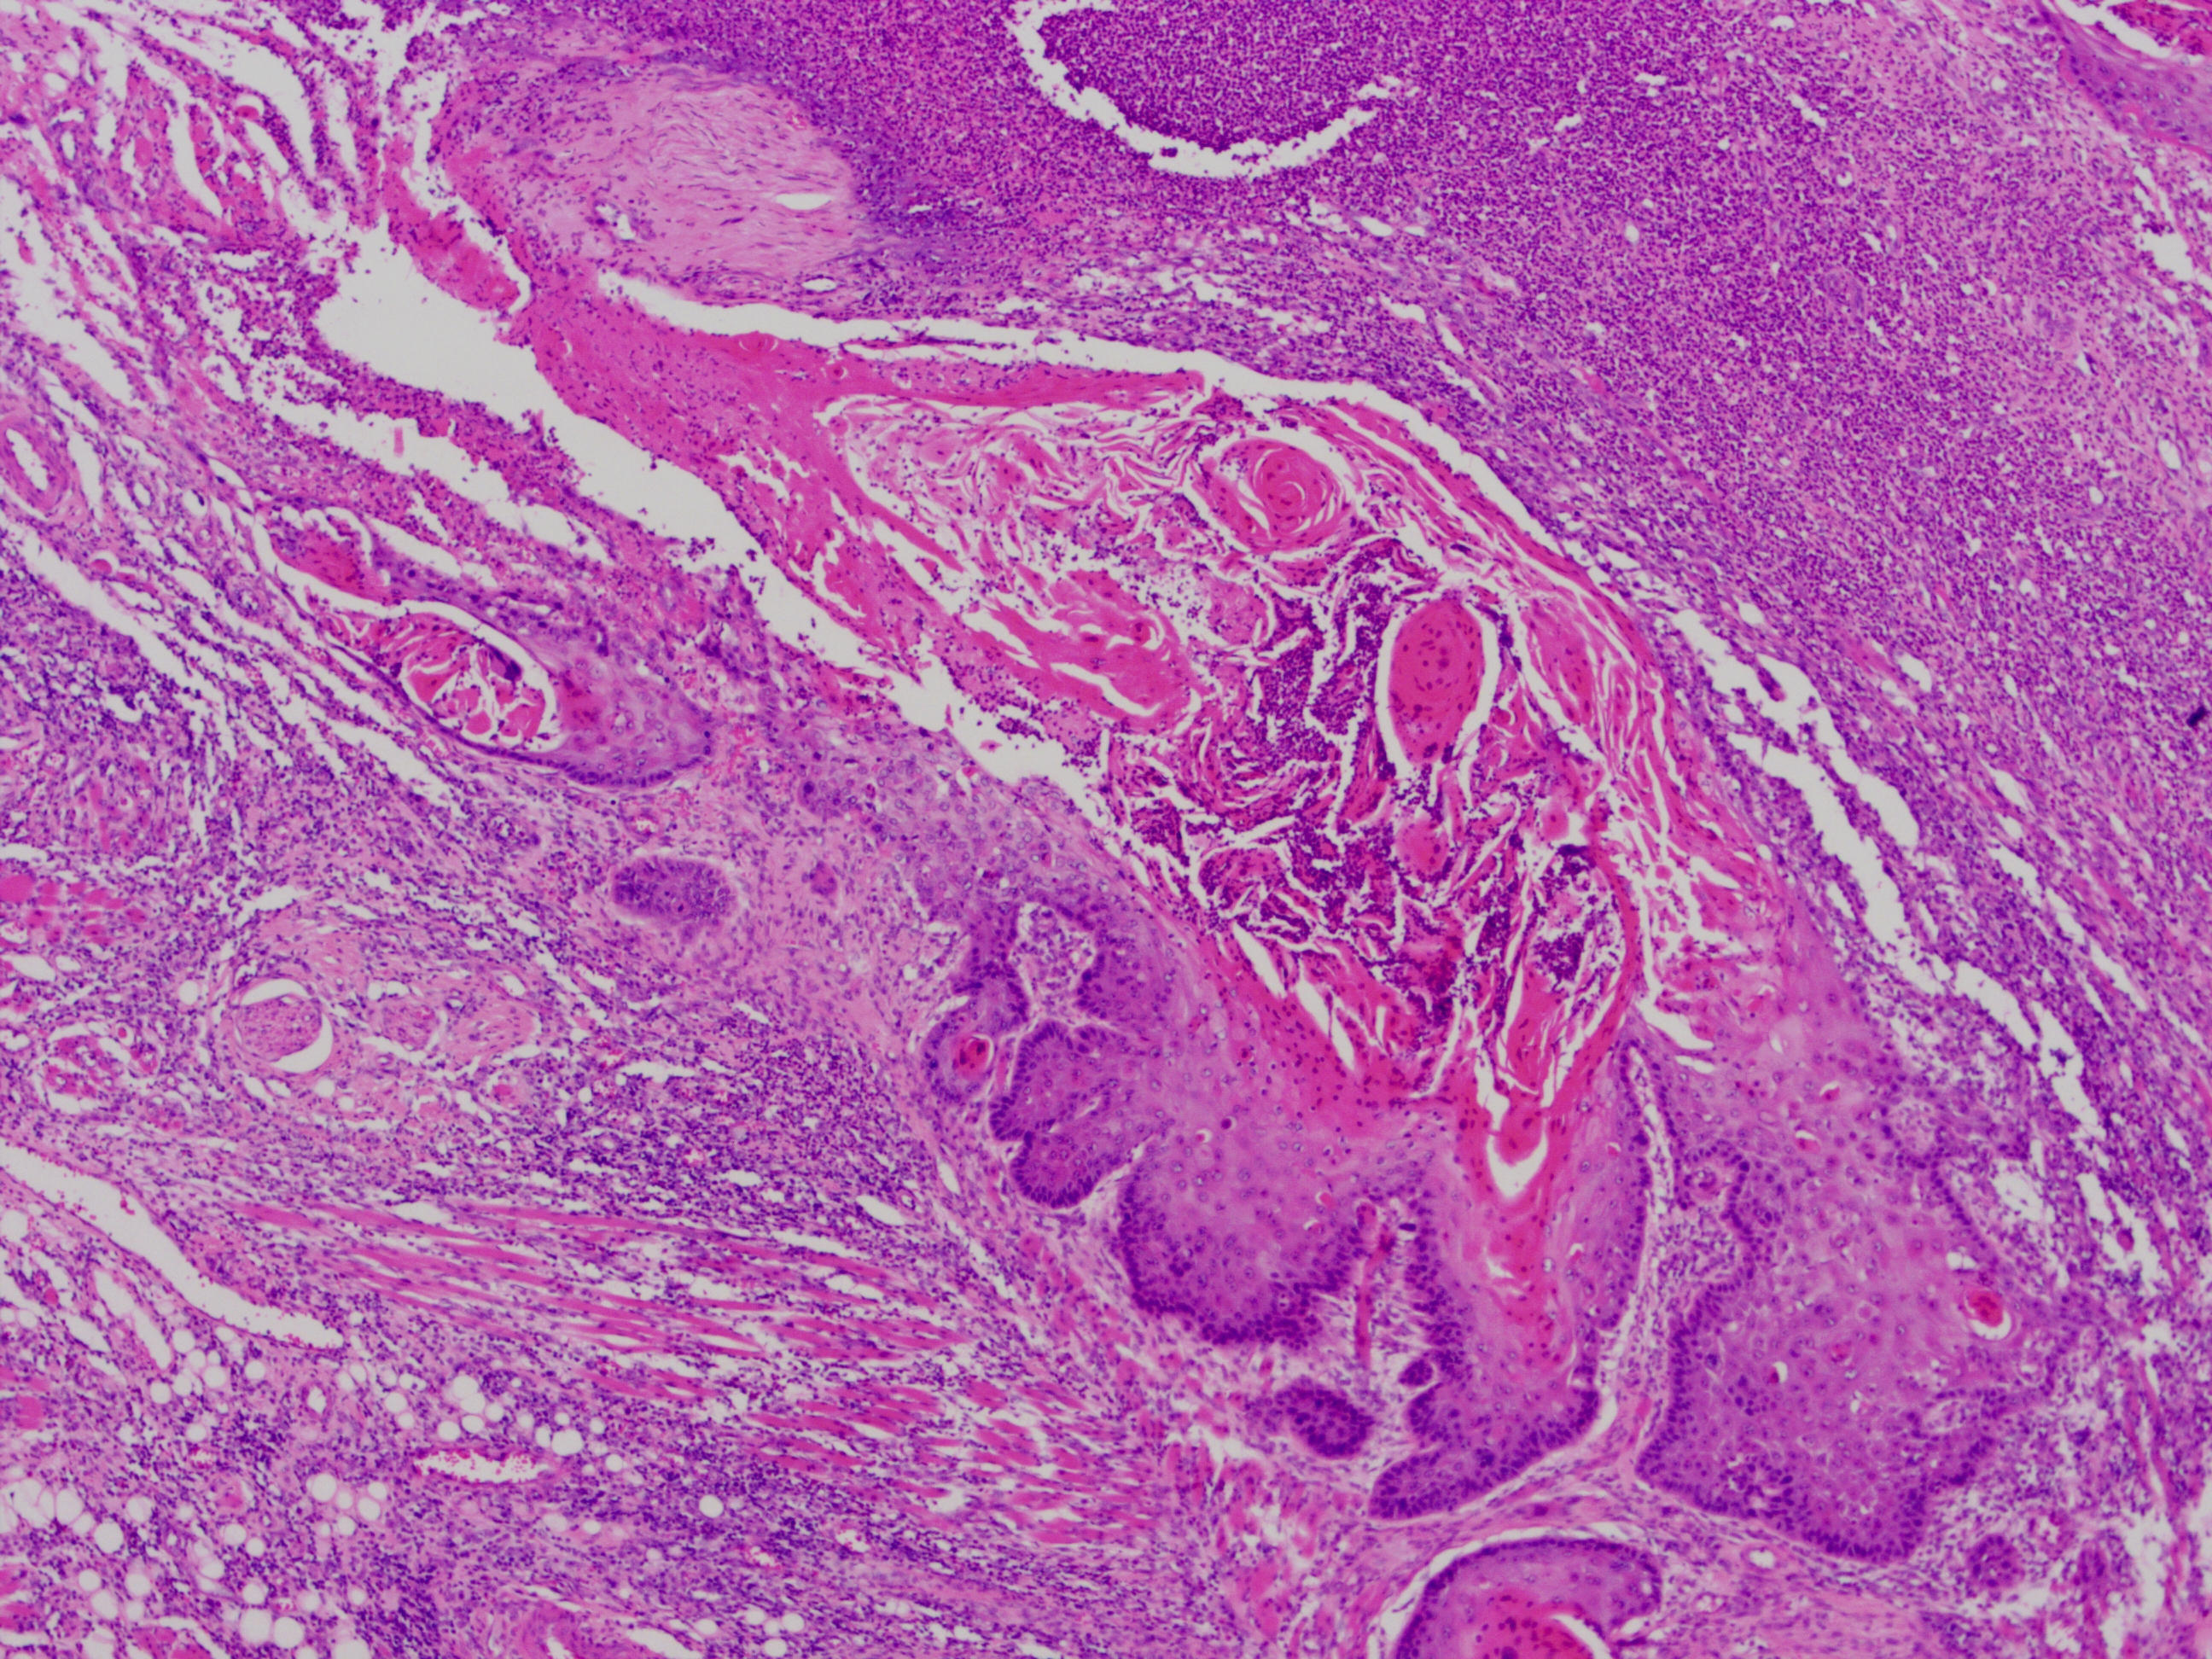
Image 1: H&E stain, original magnification x40.
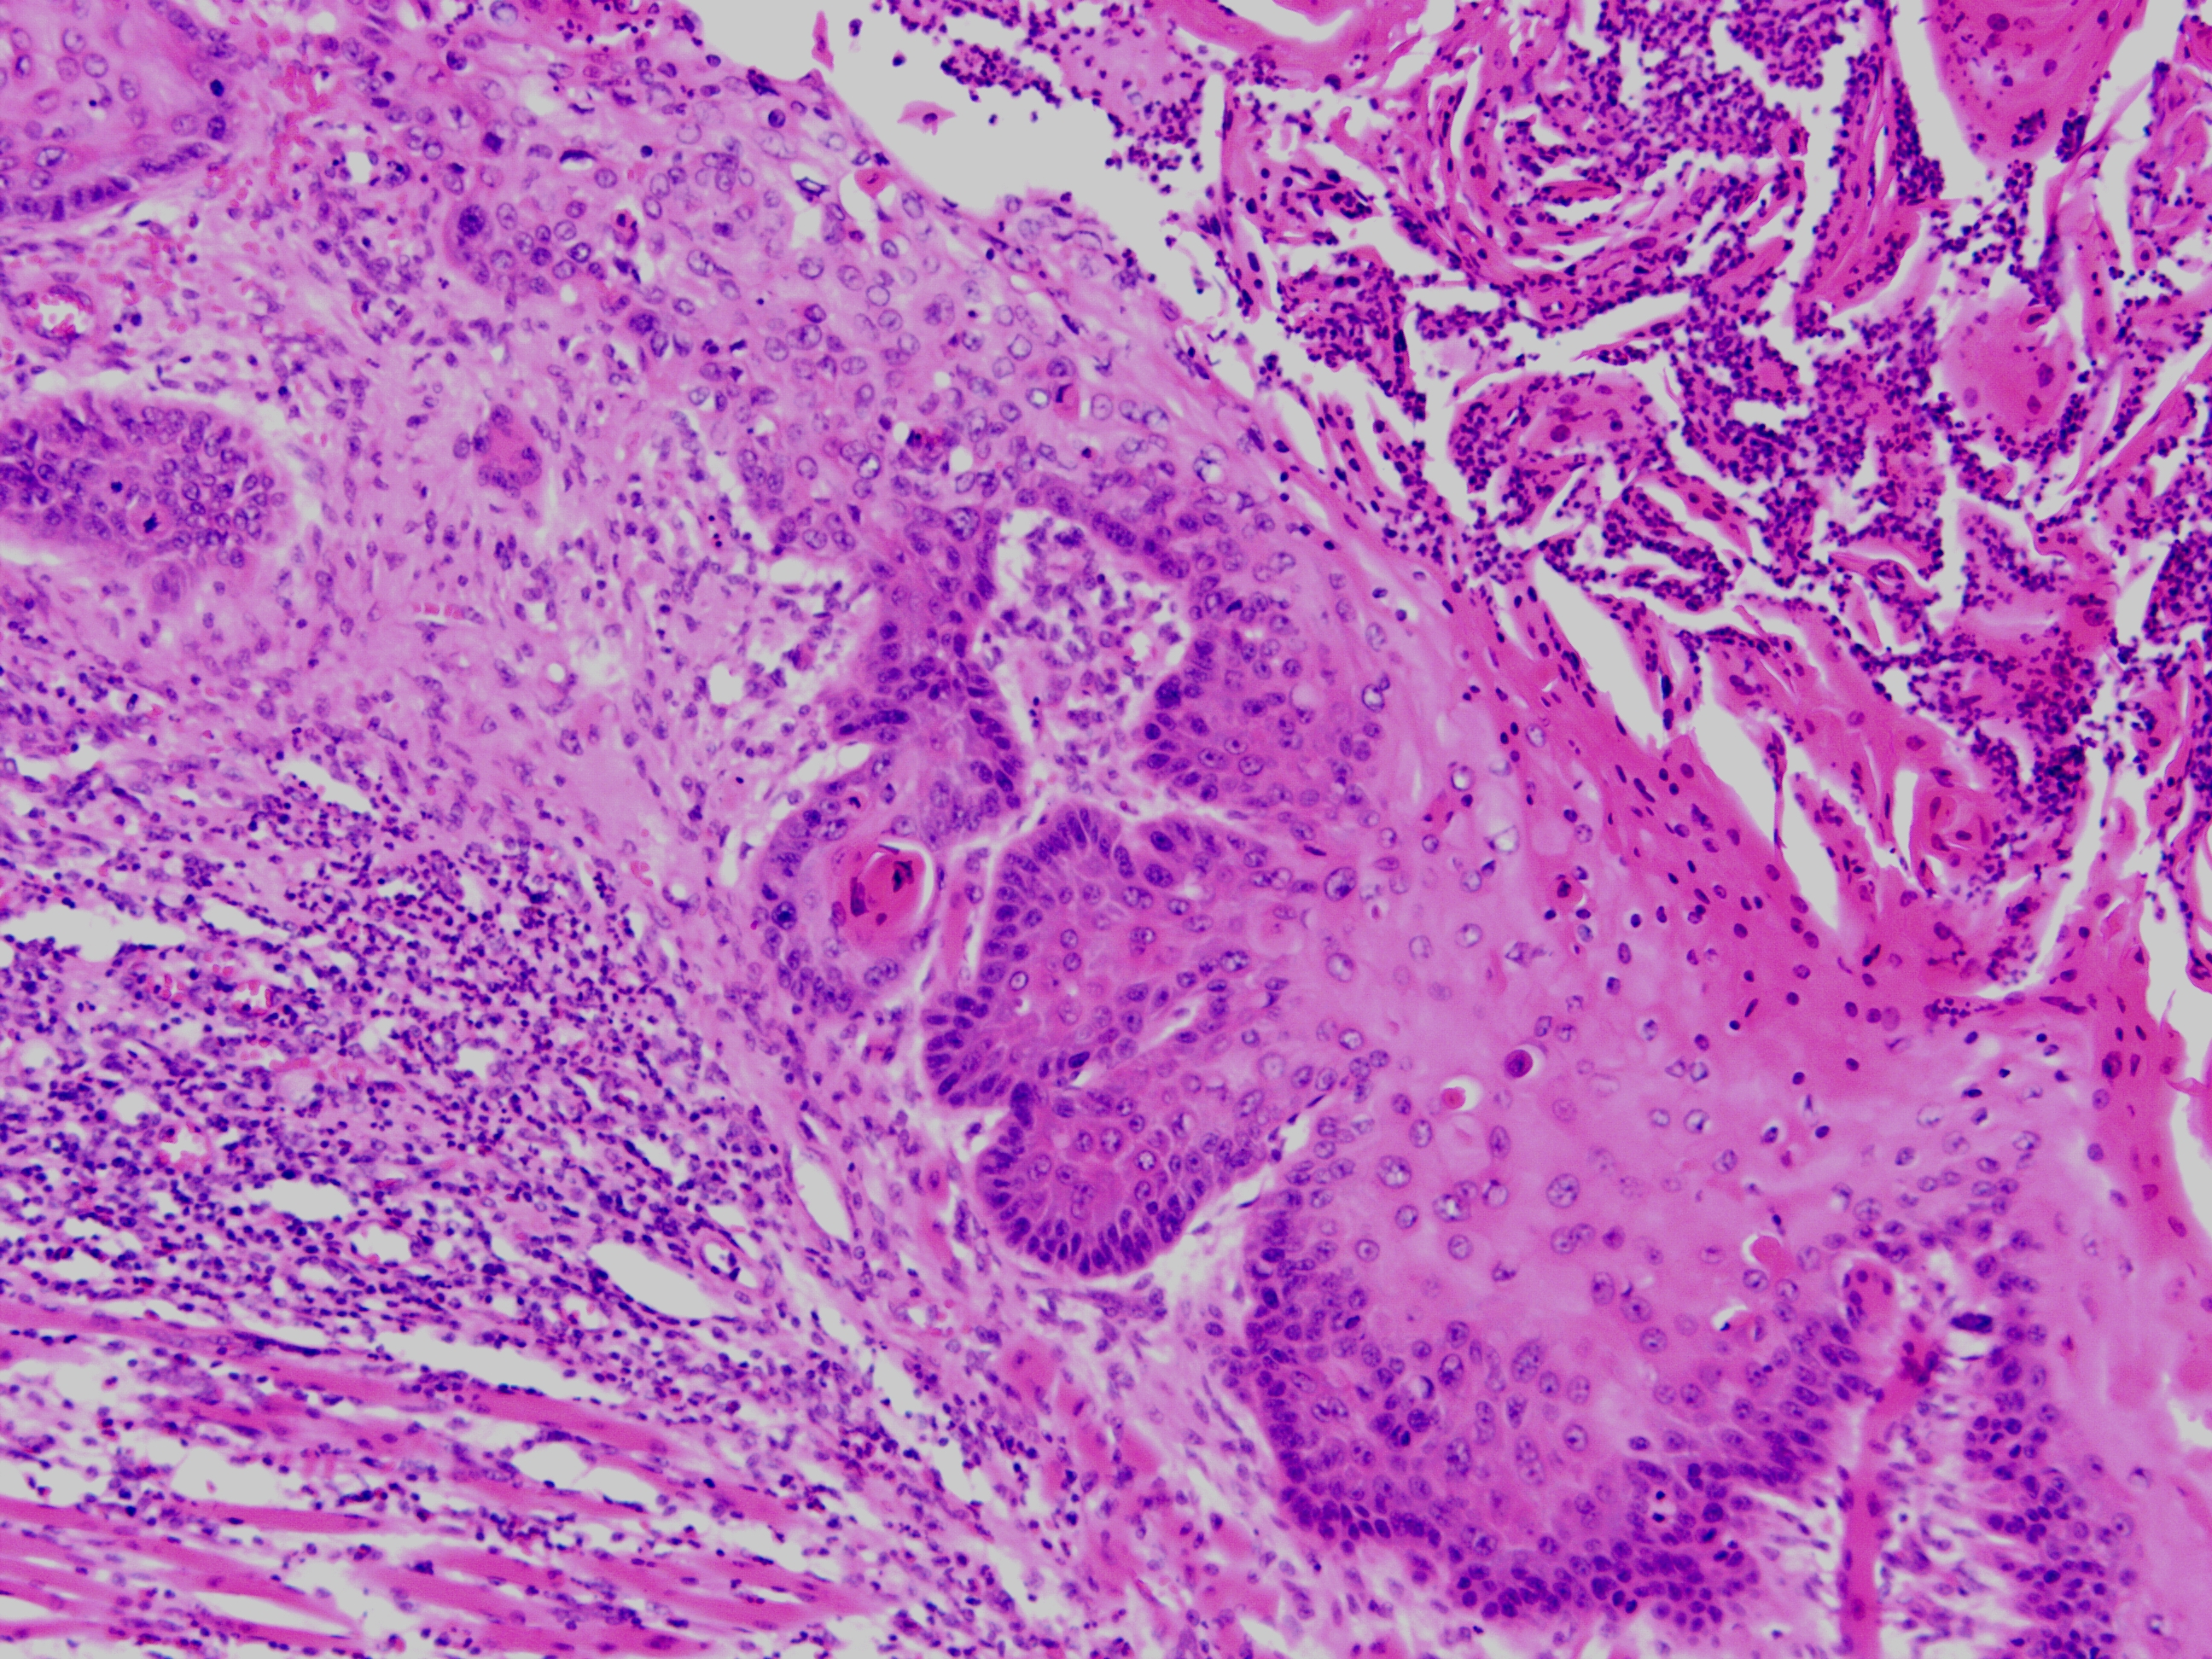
Image 2: H&E stain, original magnification x100.
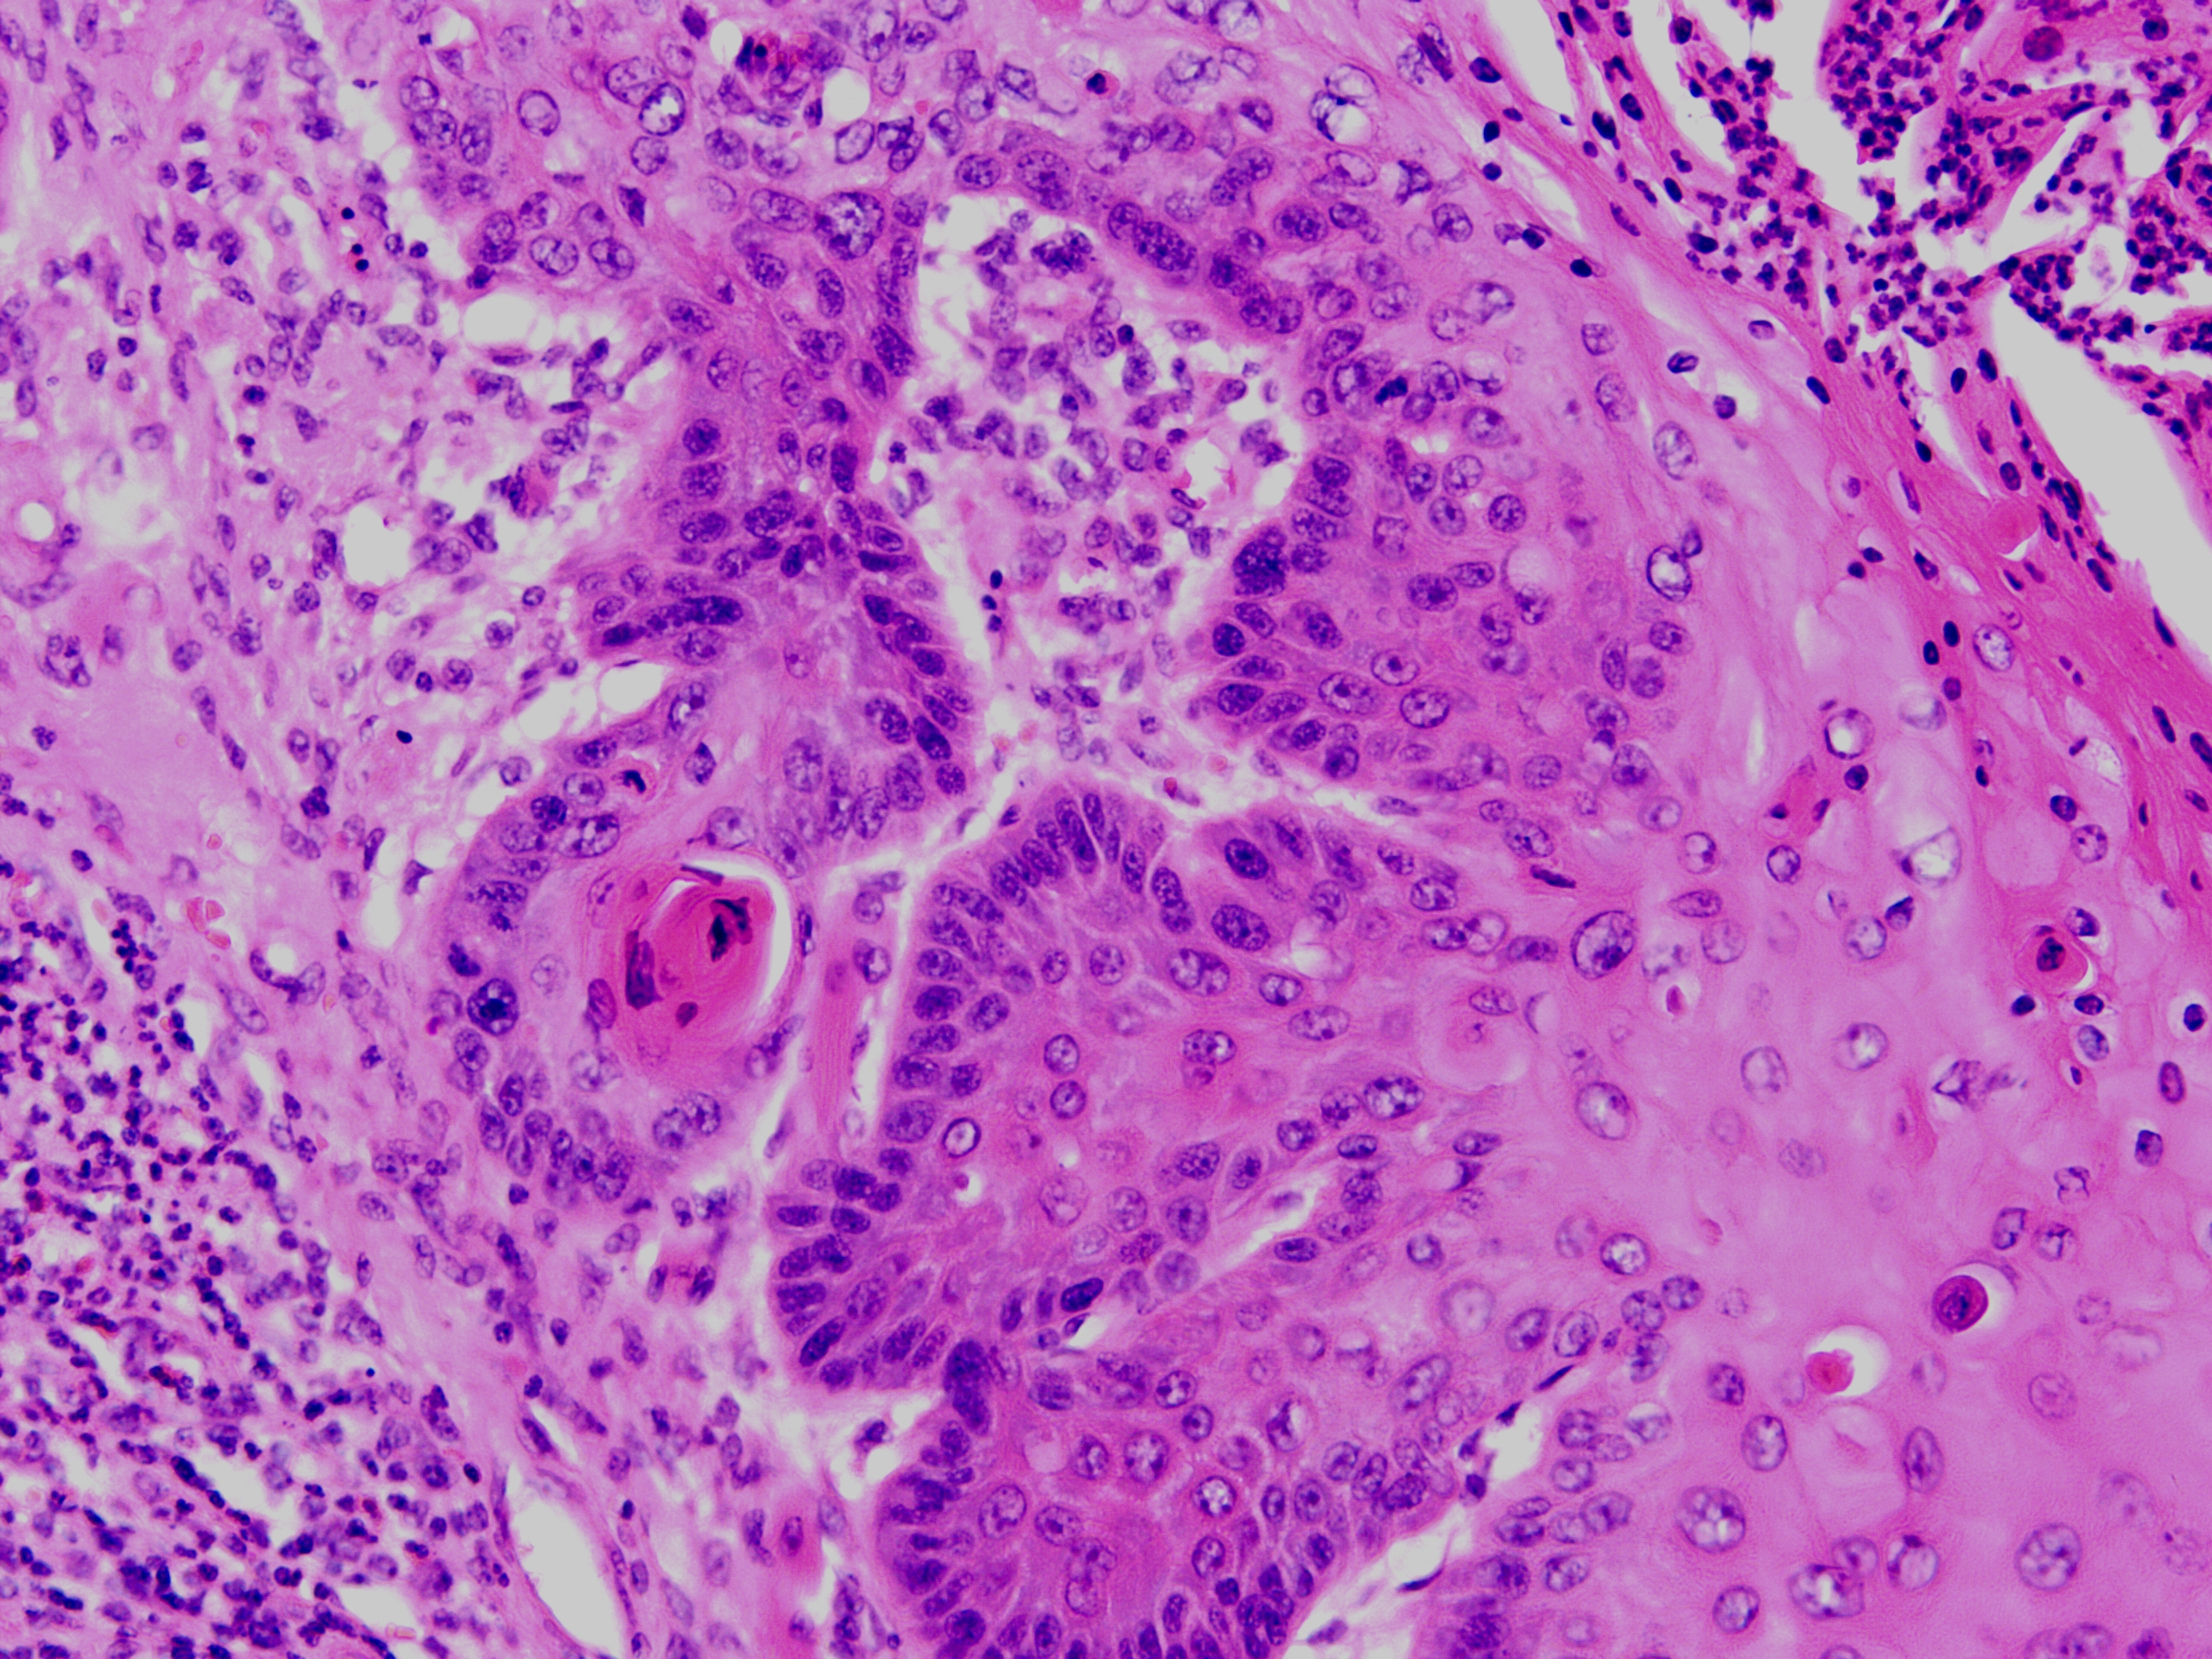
Image 3: H&E stain, original magnification x200.
H&E section from the tongue showing the central part of the tumor.
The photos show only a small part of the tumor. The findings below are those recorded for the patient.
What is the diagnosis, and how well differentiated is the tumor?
Oral squamous cell carcinoma, well differentiated.
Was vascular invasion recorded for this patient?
No.
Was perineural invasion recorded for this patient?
No.
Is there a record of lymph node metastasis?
No, none was recorded.
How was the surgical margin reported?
Clear of tumor.